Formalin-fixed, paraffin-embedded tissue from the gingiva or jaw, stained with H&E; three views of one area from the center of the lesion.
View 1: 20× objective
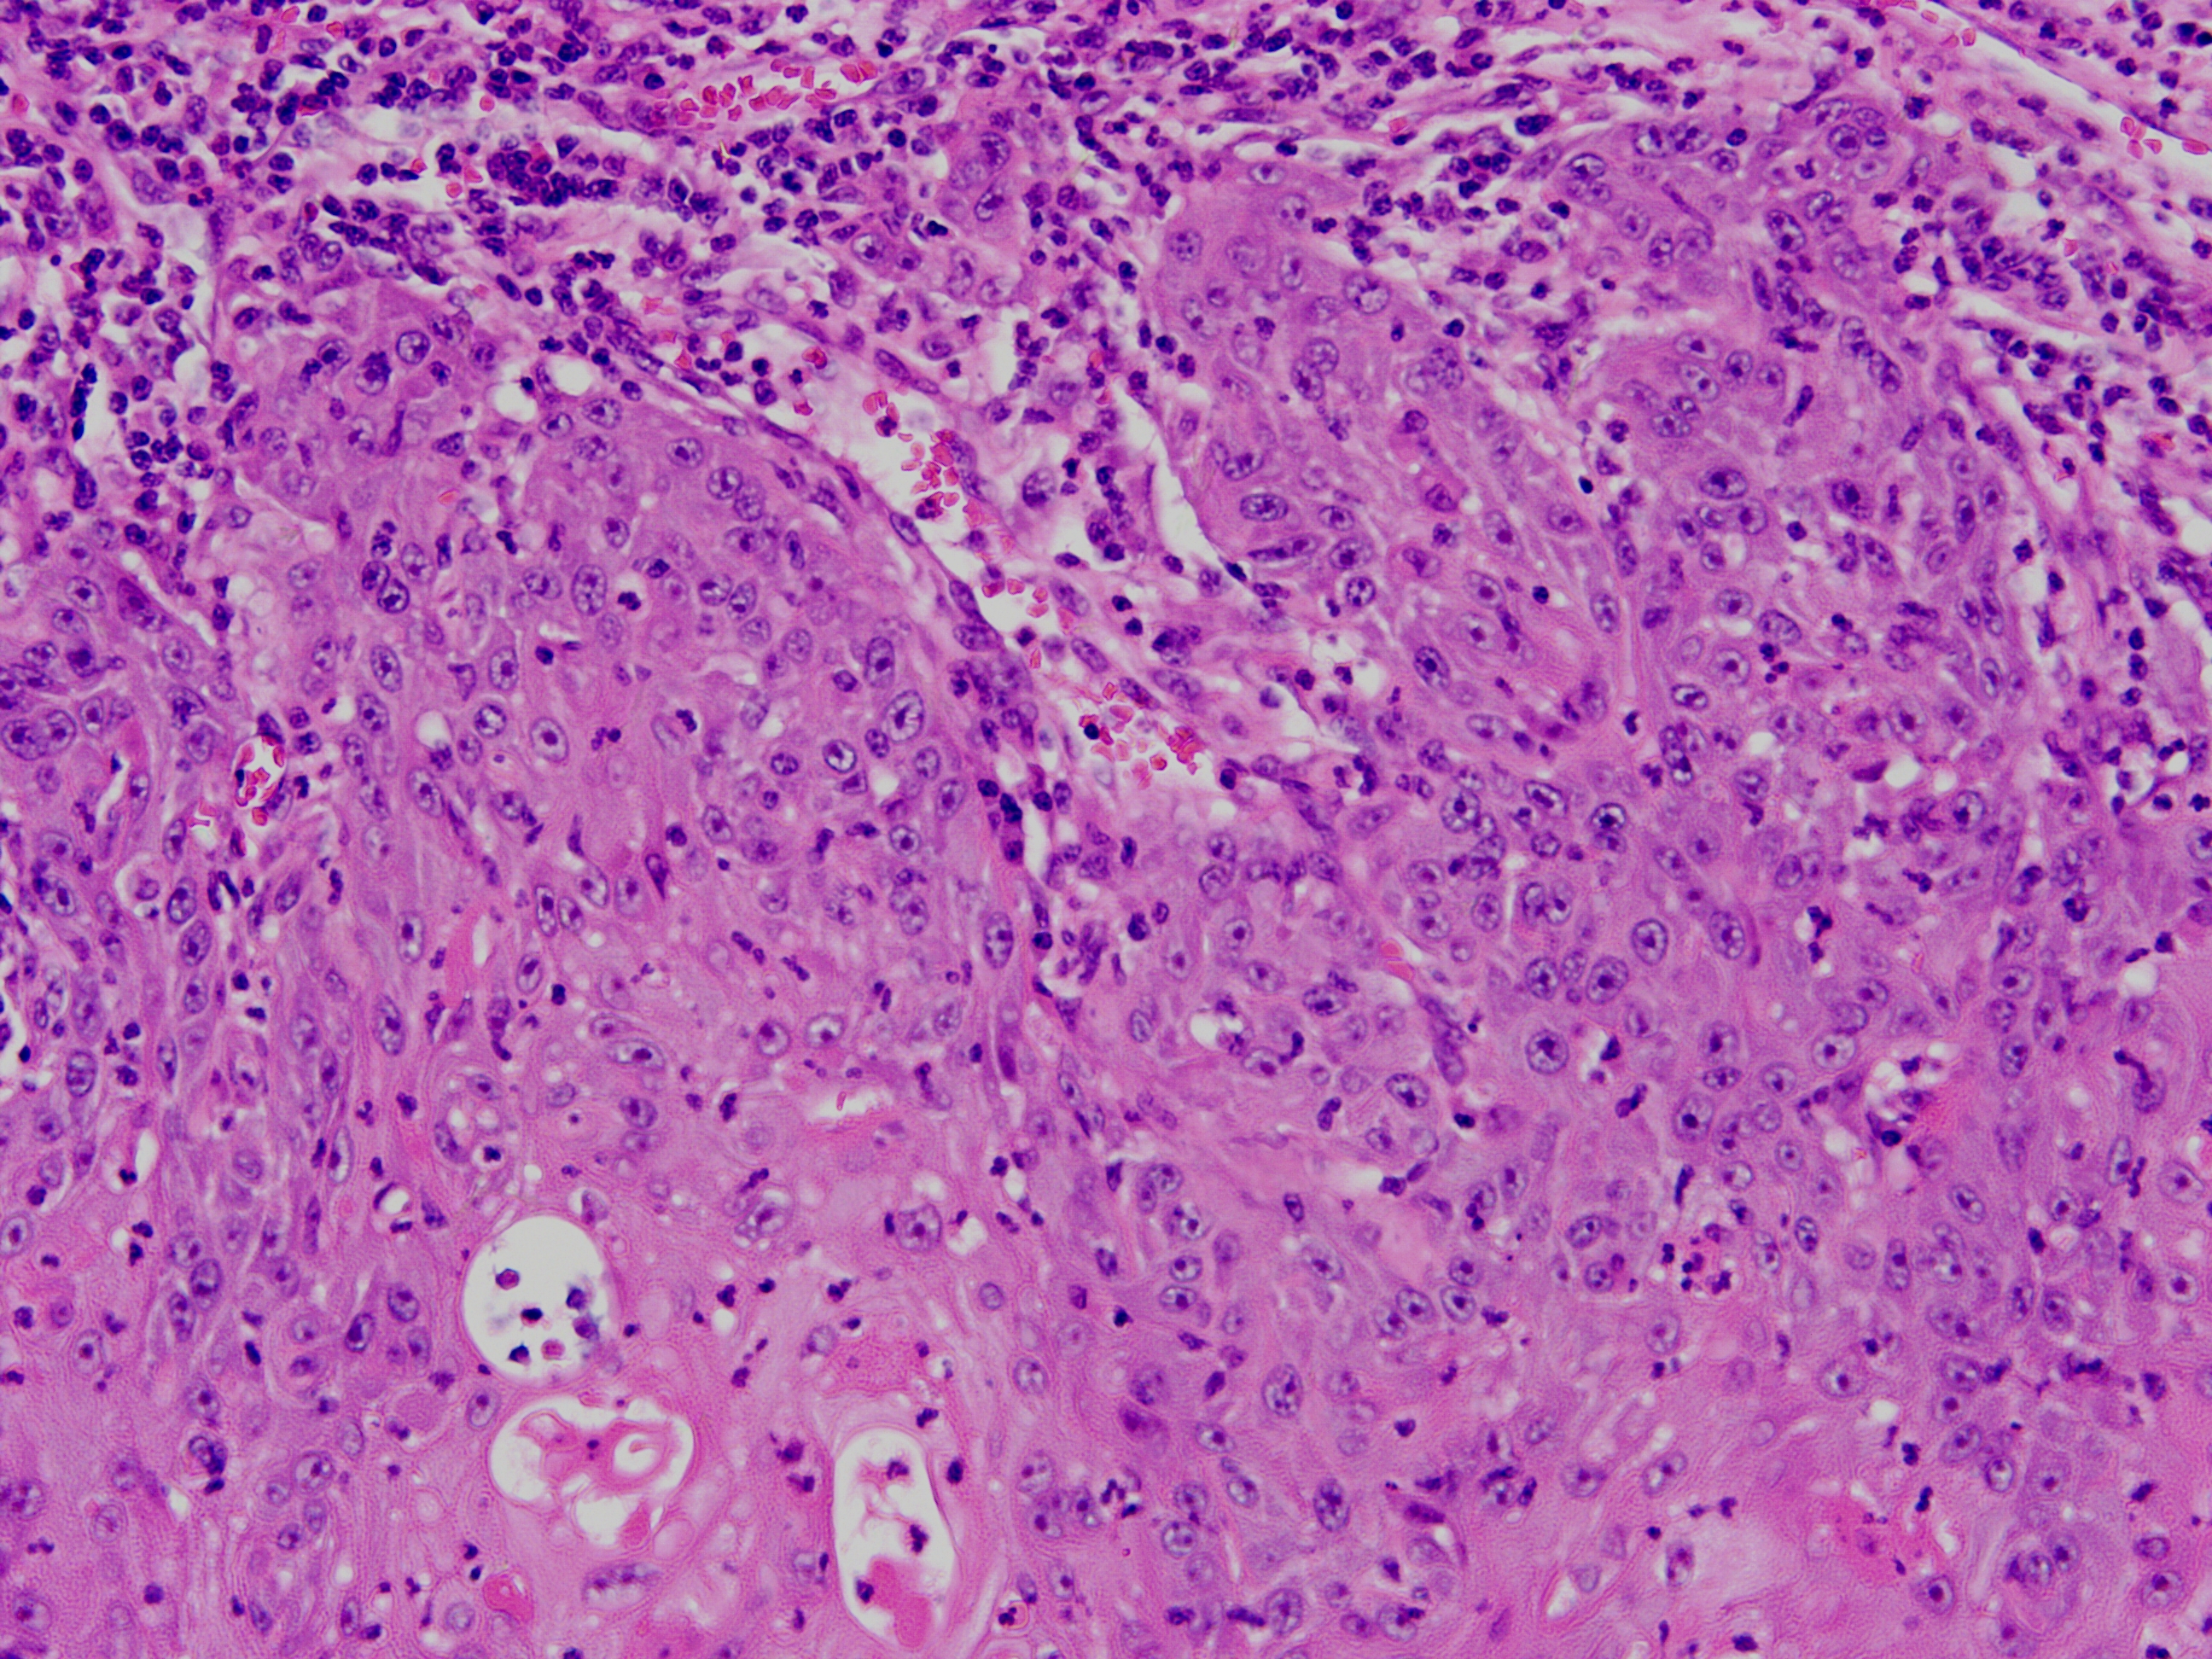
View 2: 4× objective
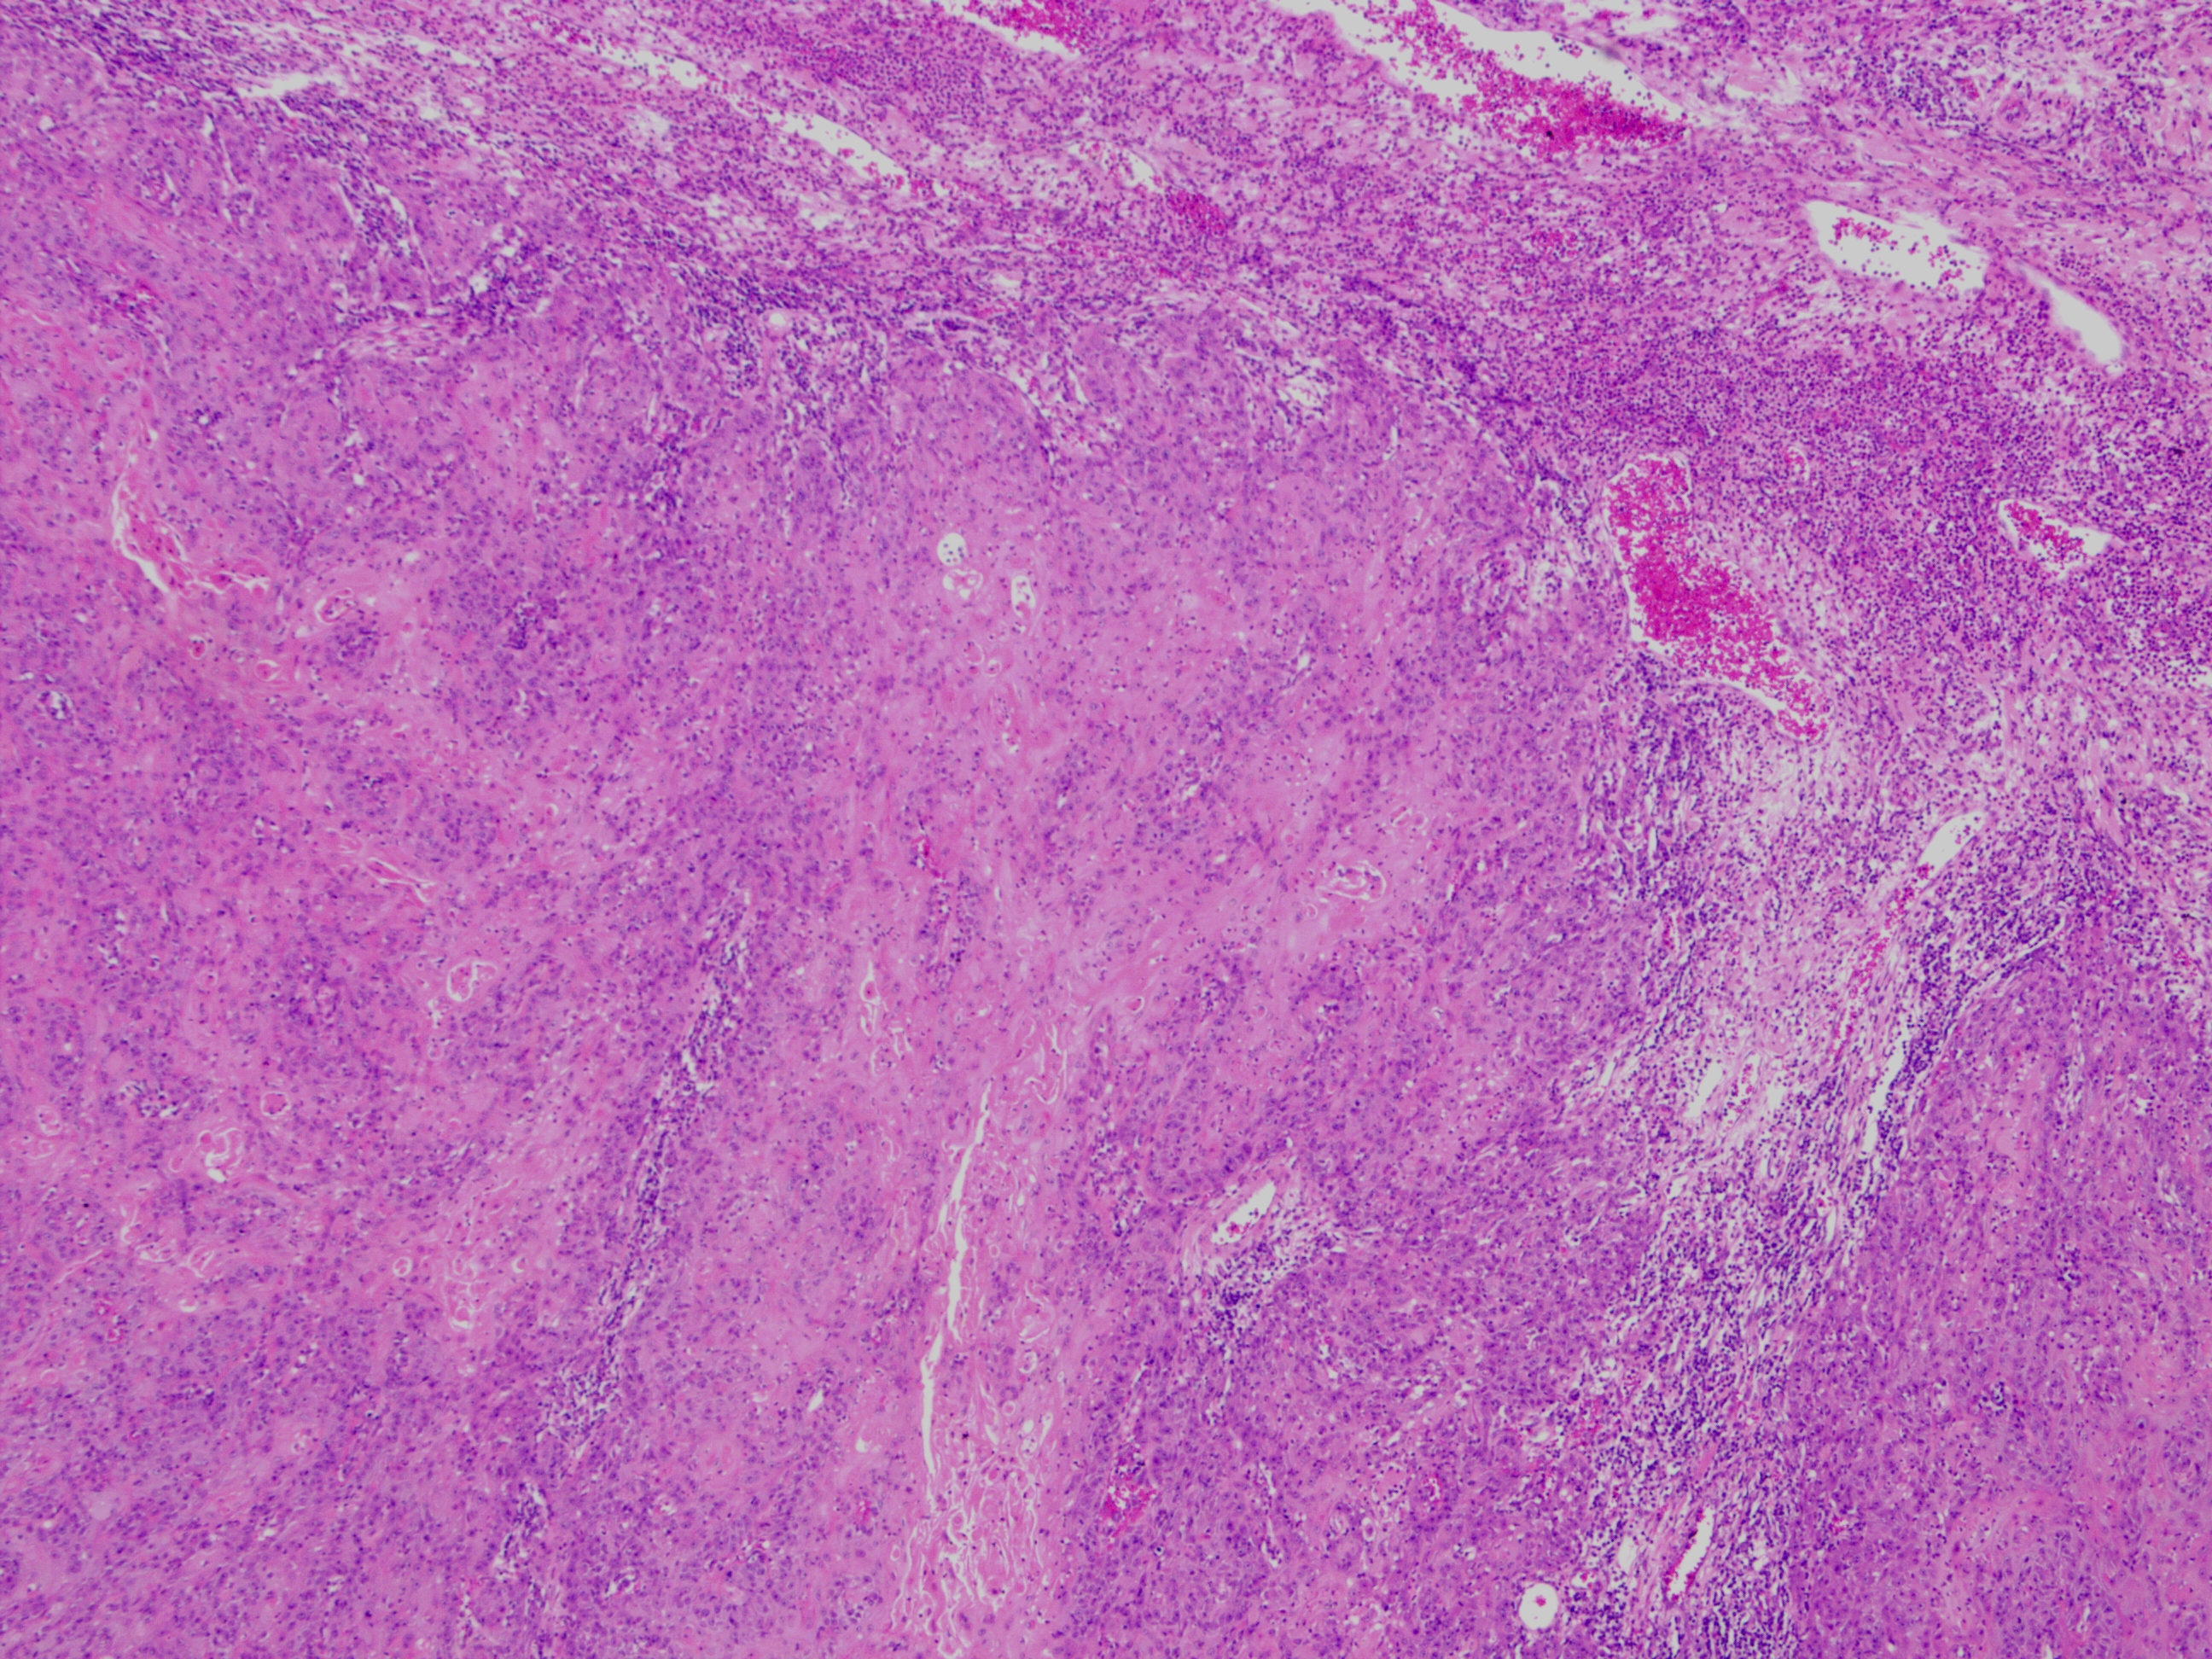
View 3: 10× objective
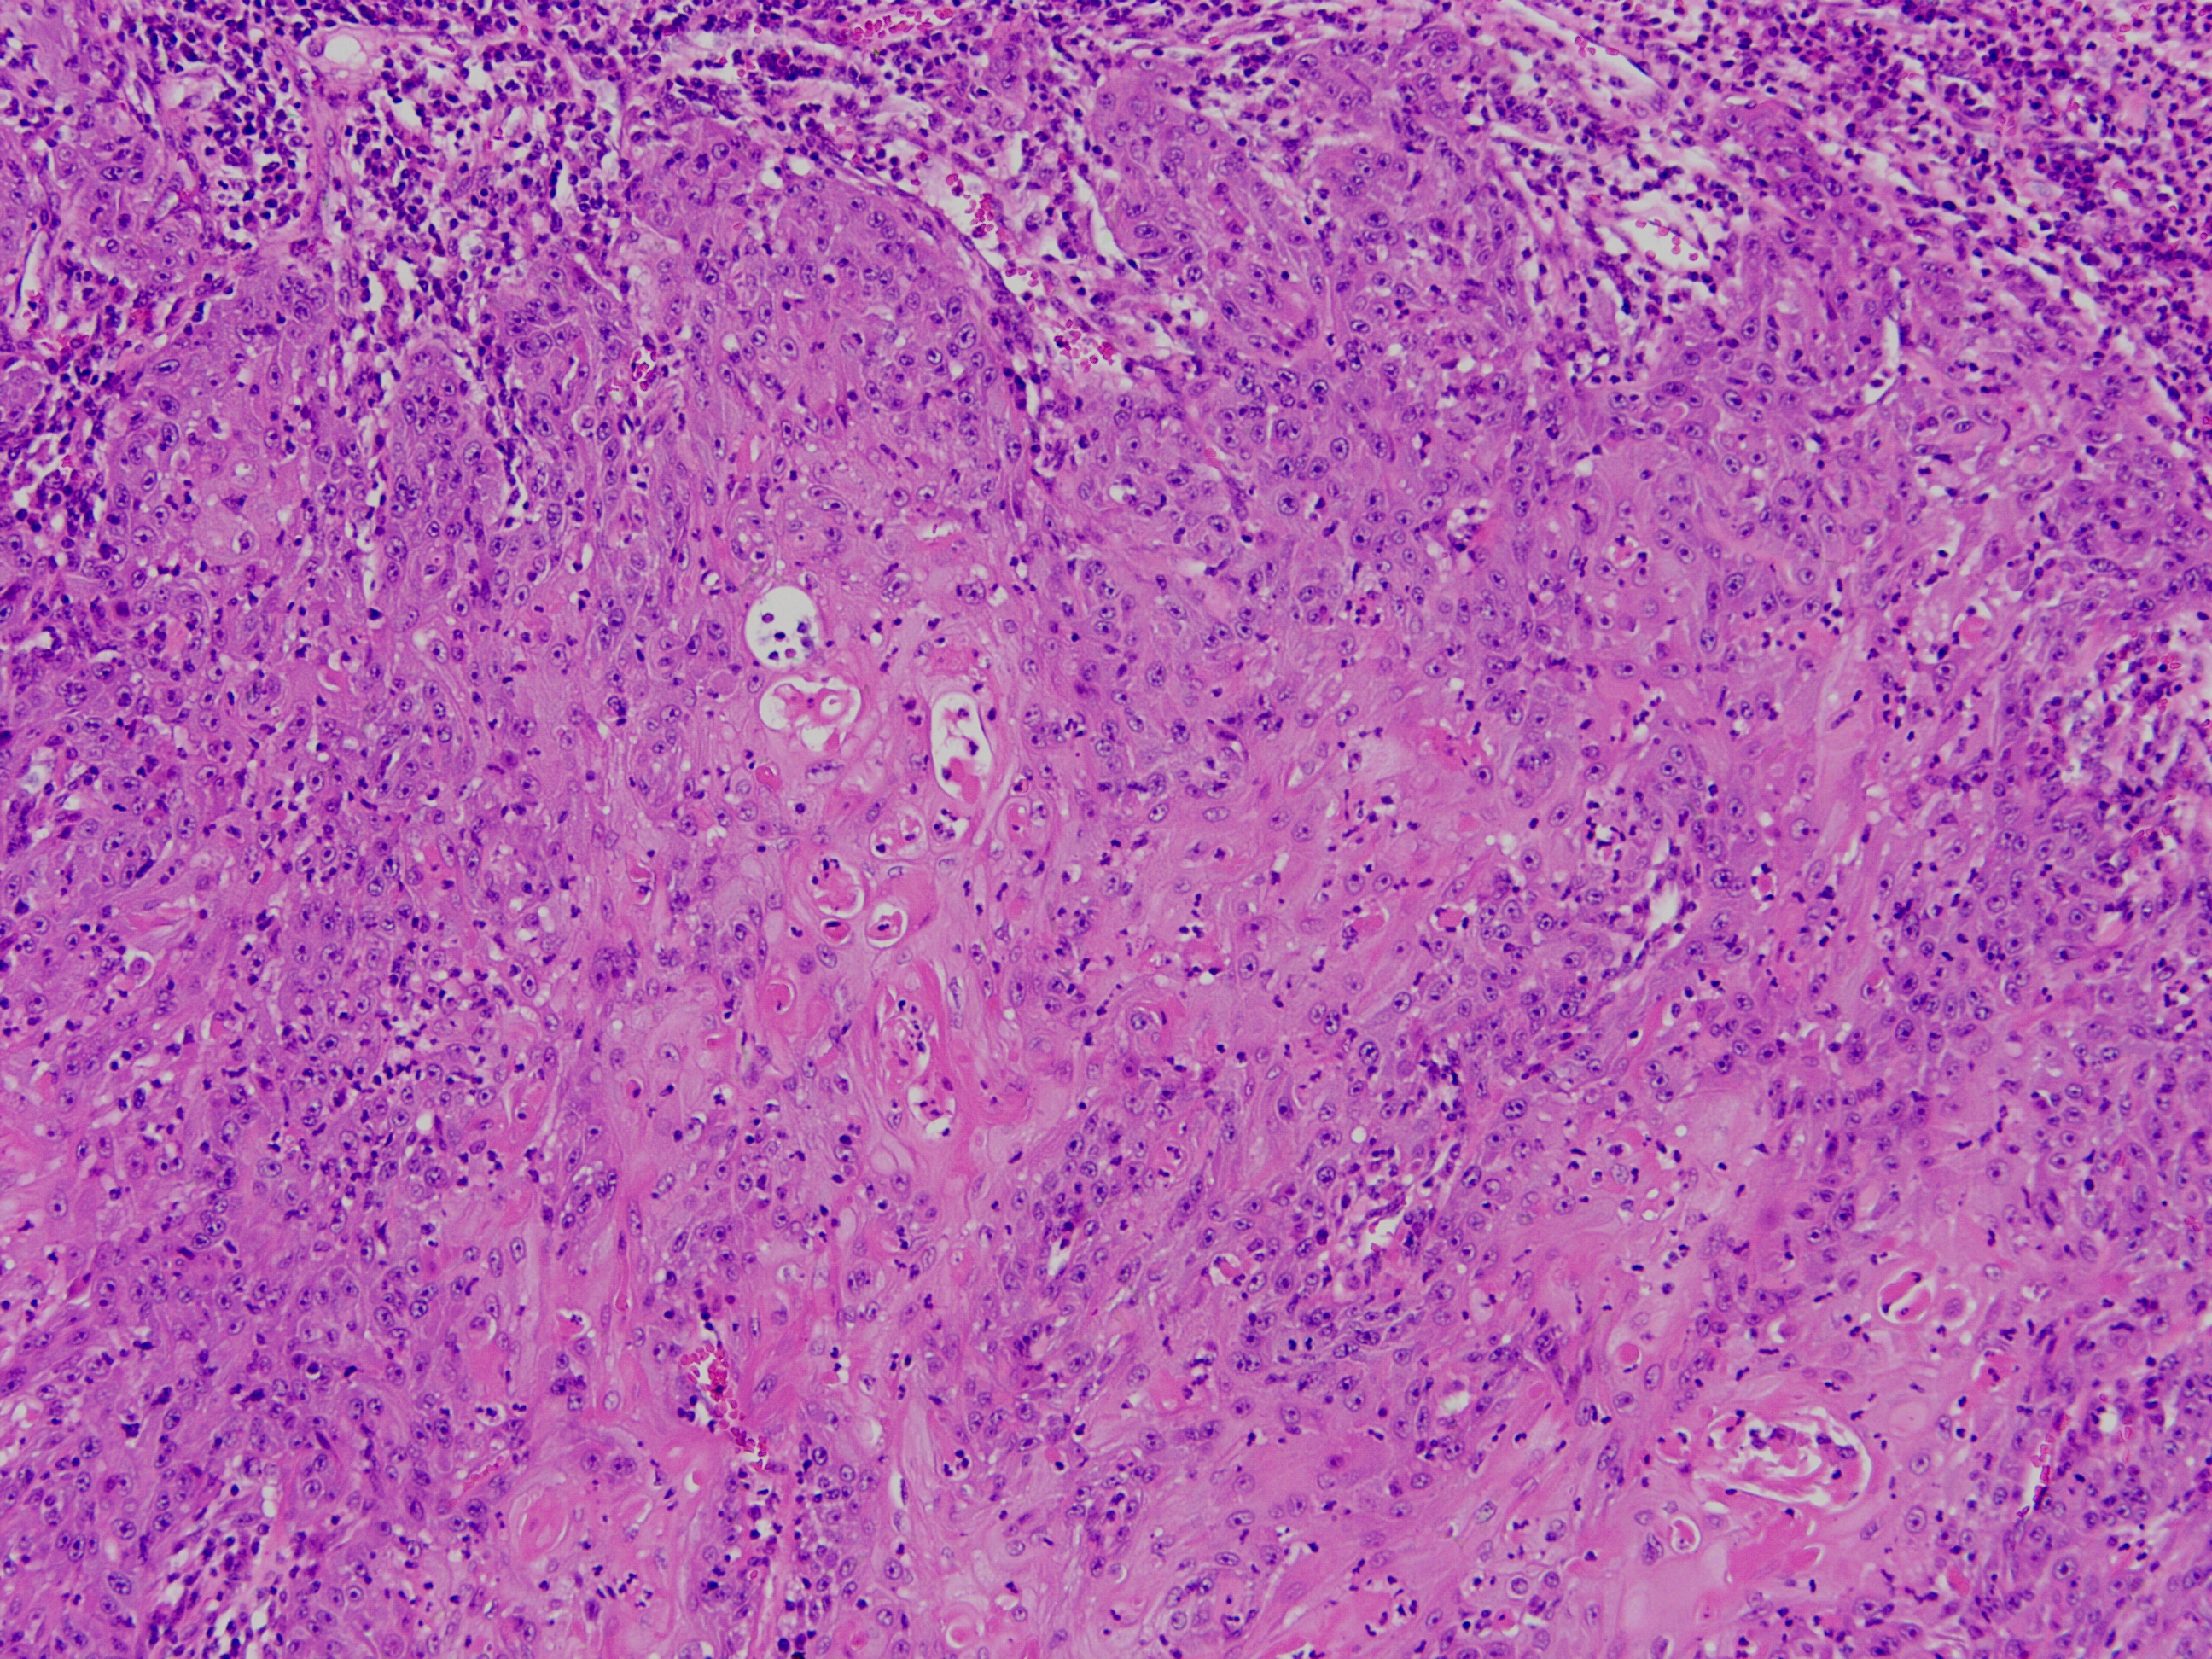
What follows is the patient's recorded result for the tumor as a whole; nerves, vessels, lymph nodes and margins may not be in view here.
The recorded diagnosis is oral squamous cell carcinoma, moderately differentiated. The record shows no vascular invasion, perineural invasion or regional lymph node metastasis. The surgical margin was negative.